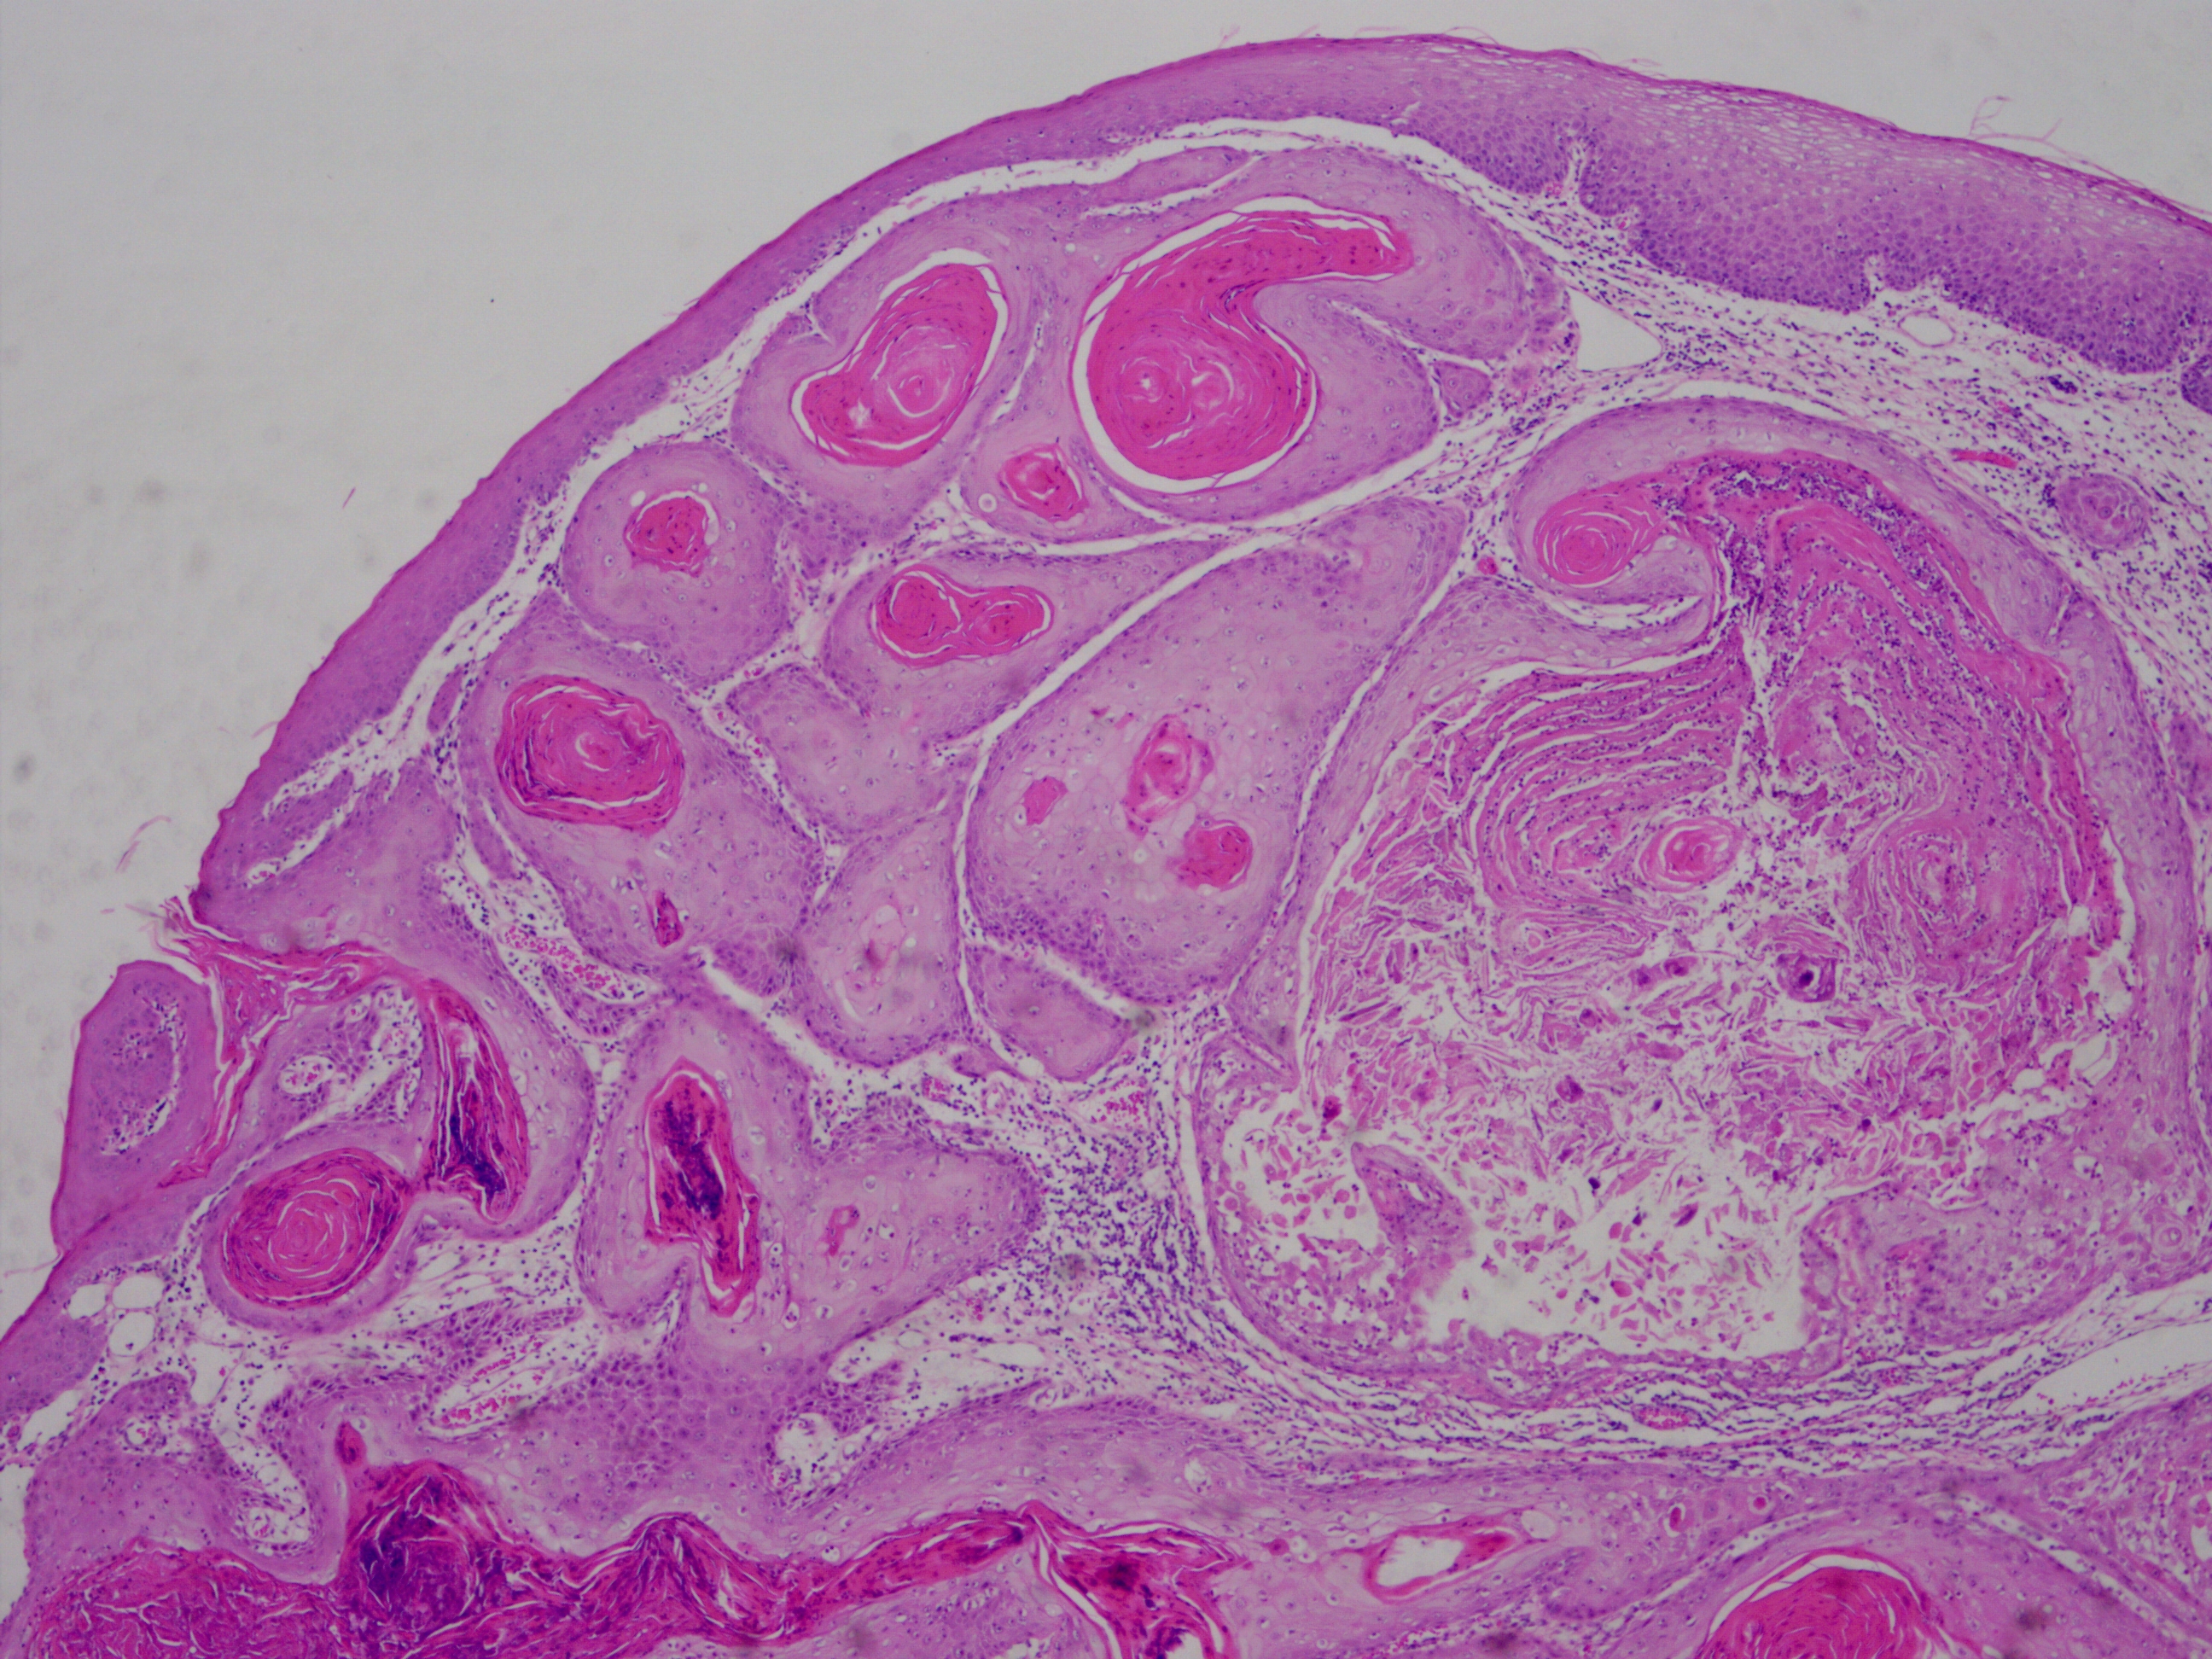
Above: 4× objective.
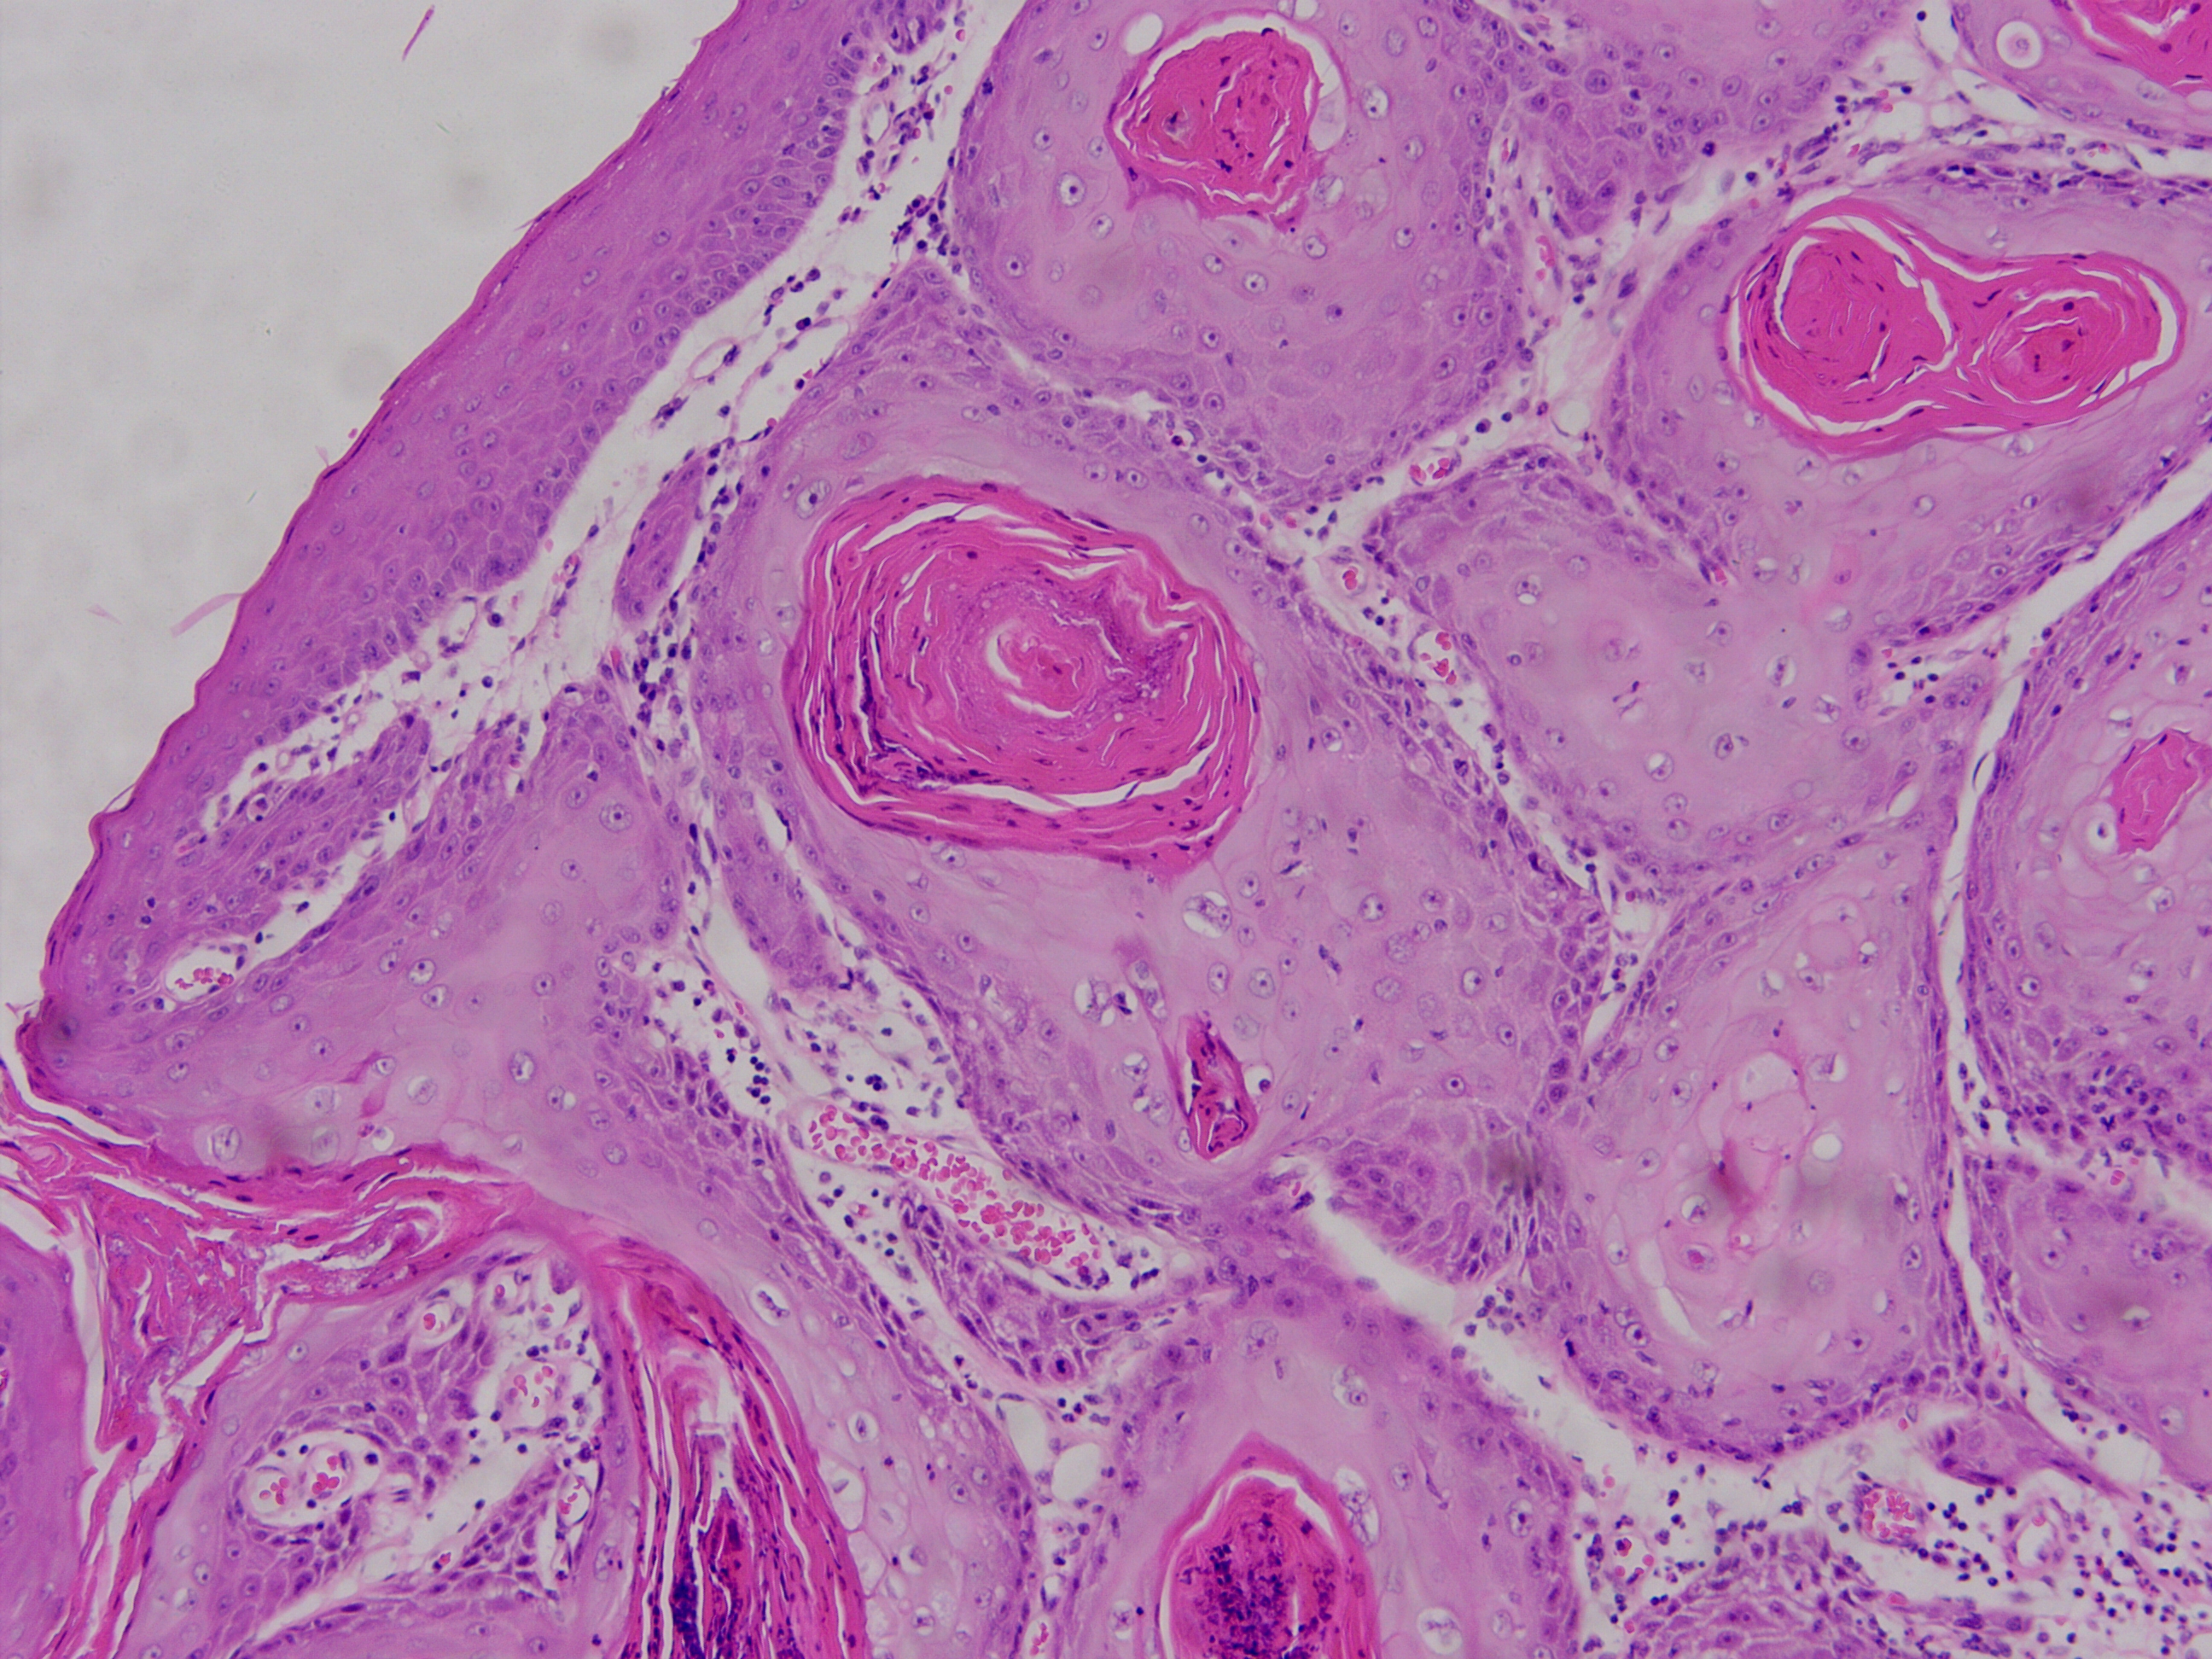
Above: 10× objective.
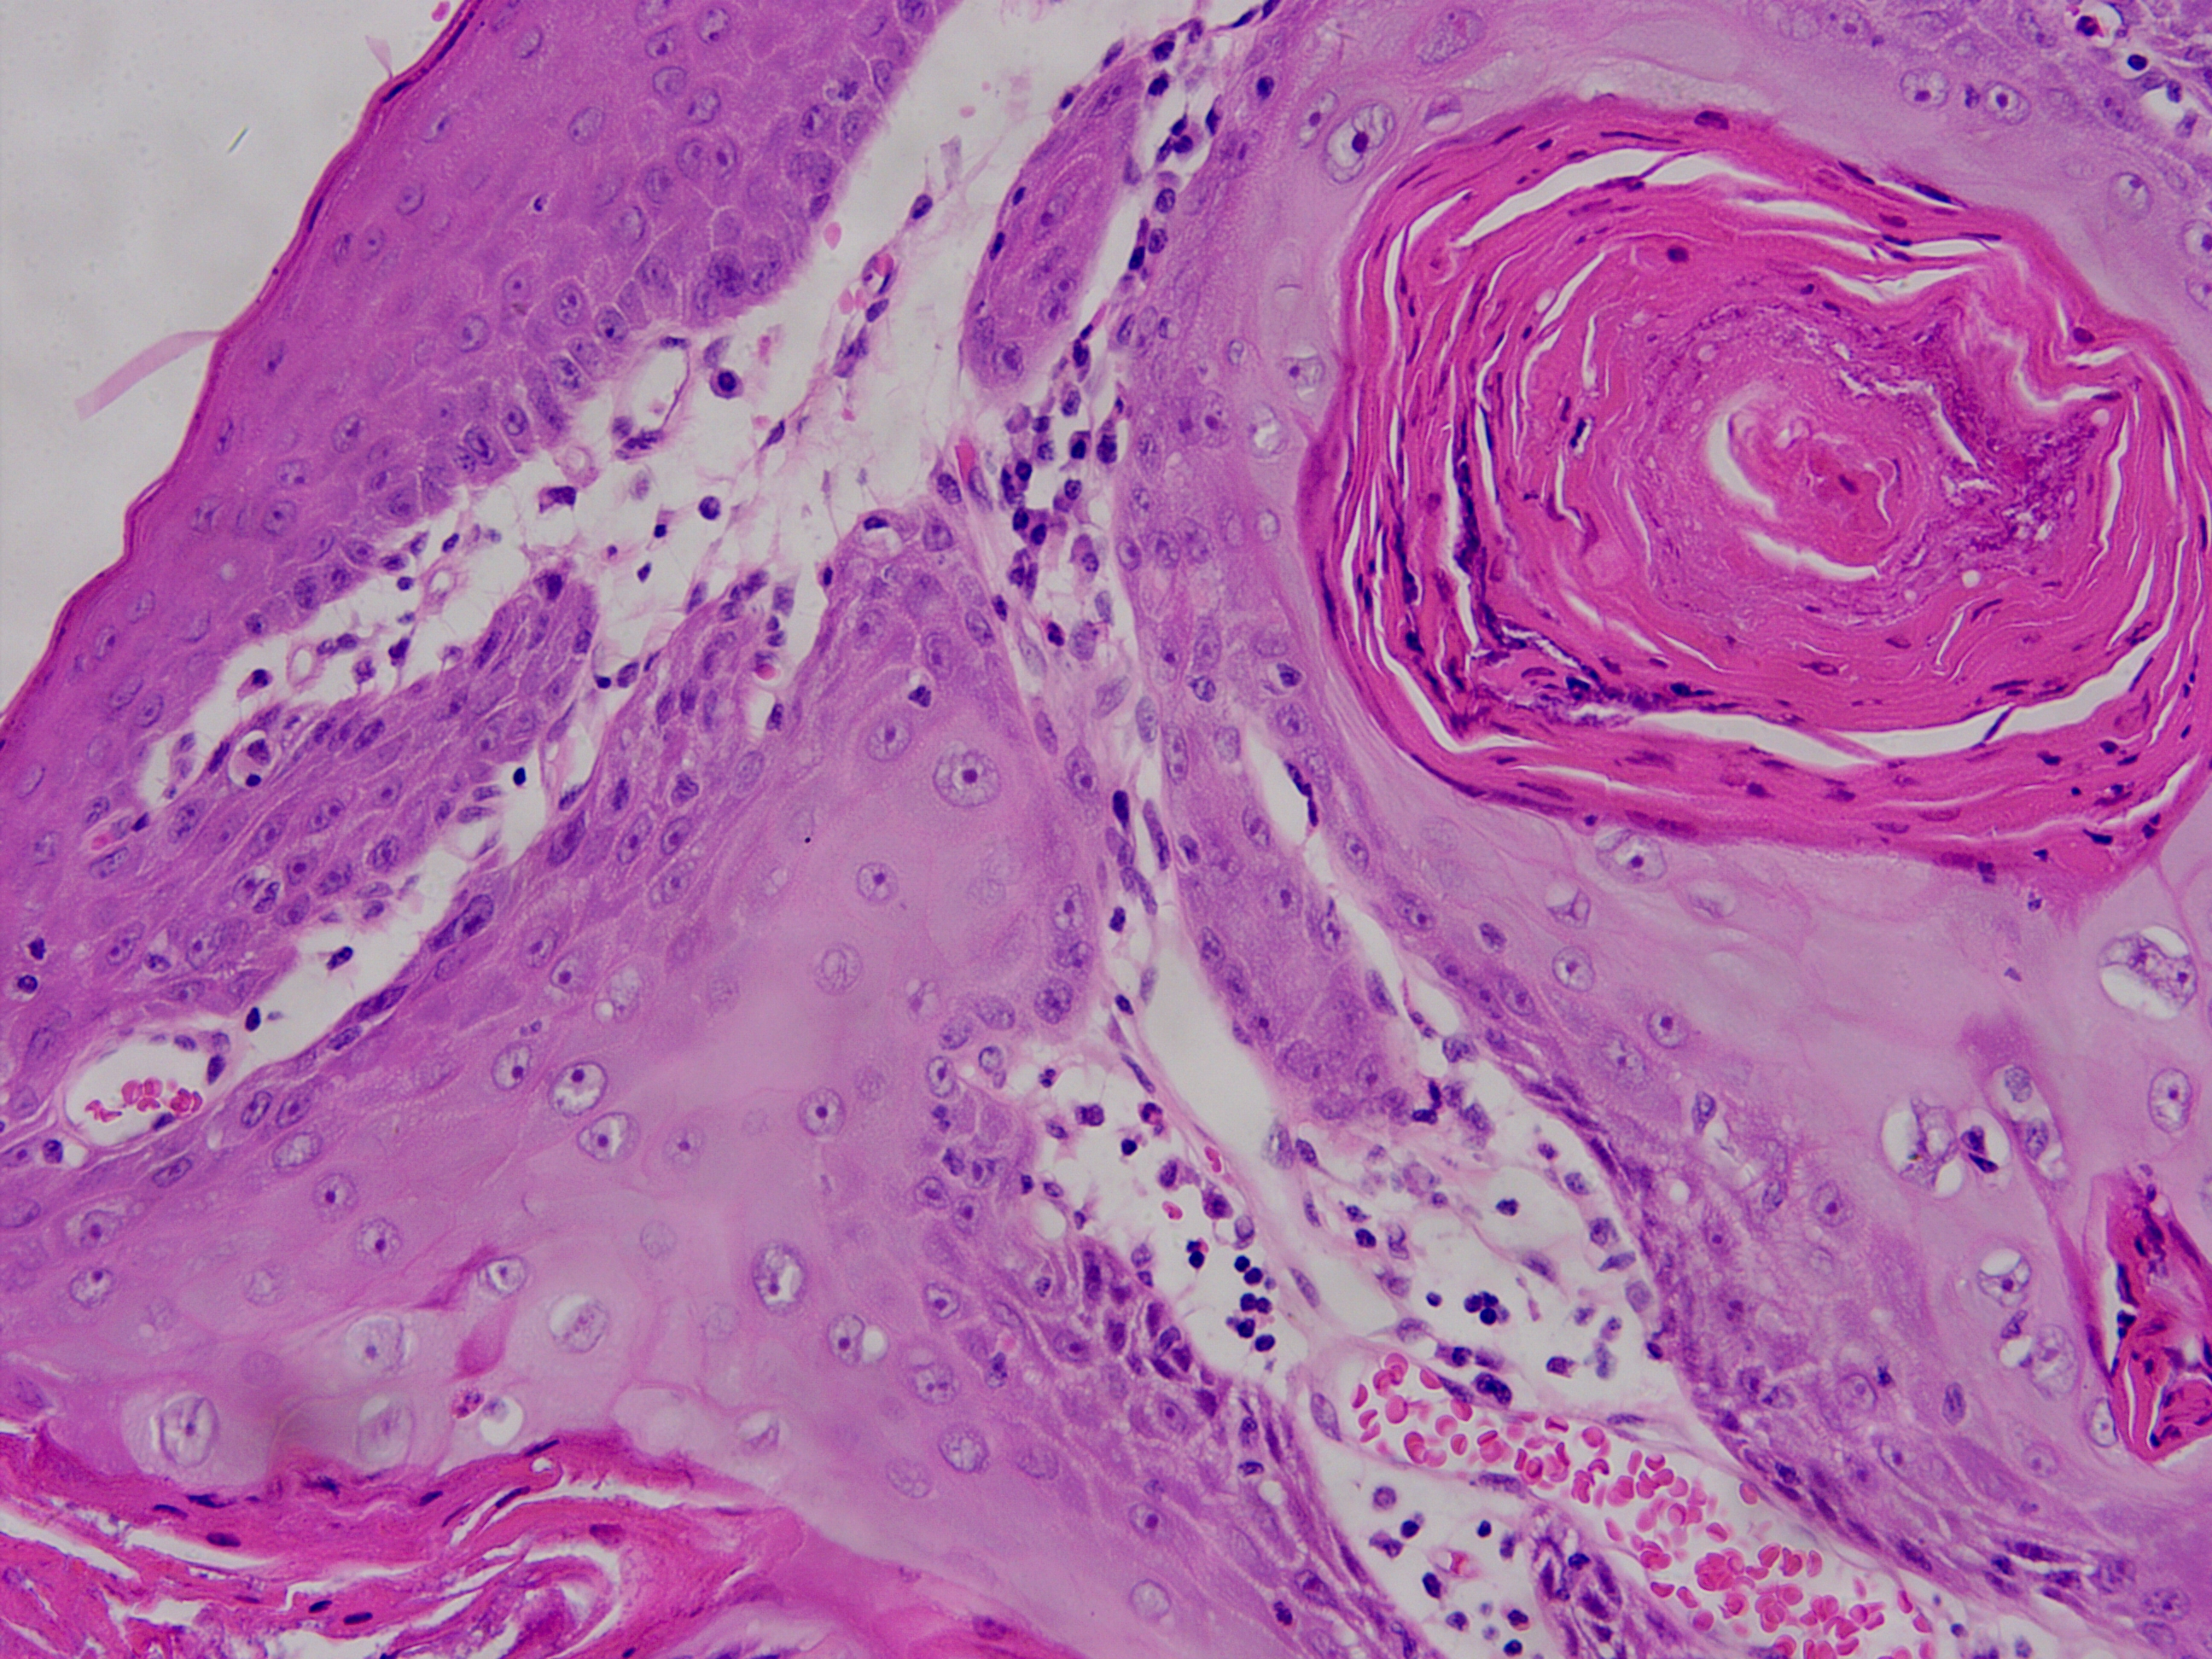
Above: 20× objective.
Light microscopy, hematoxylin and eosin stain, tissue from the tongue. In view is the lesion.
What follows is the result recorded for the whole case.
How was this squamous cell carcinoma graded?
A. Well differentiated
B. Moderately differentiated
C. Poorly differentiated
Moderately differentiated (option B).